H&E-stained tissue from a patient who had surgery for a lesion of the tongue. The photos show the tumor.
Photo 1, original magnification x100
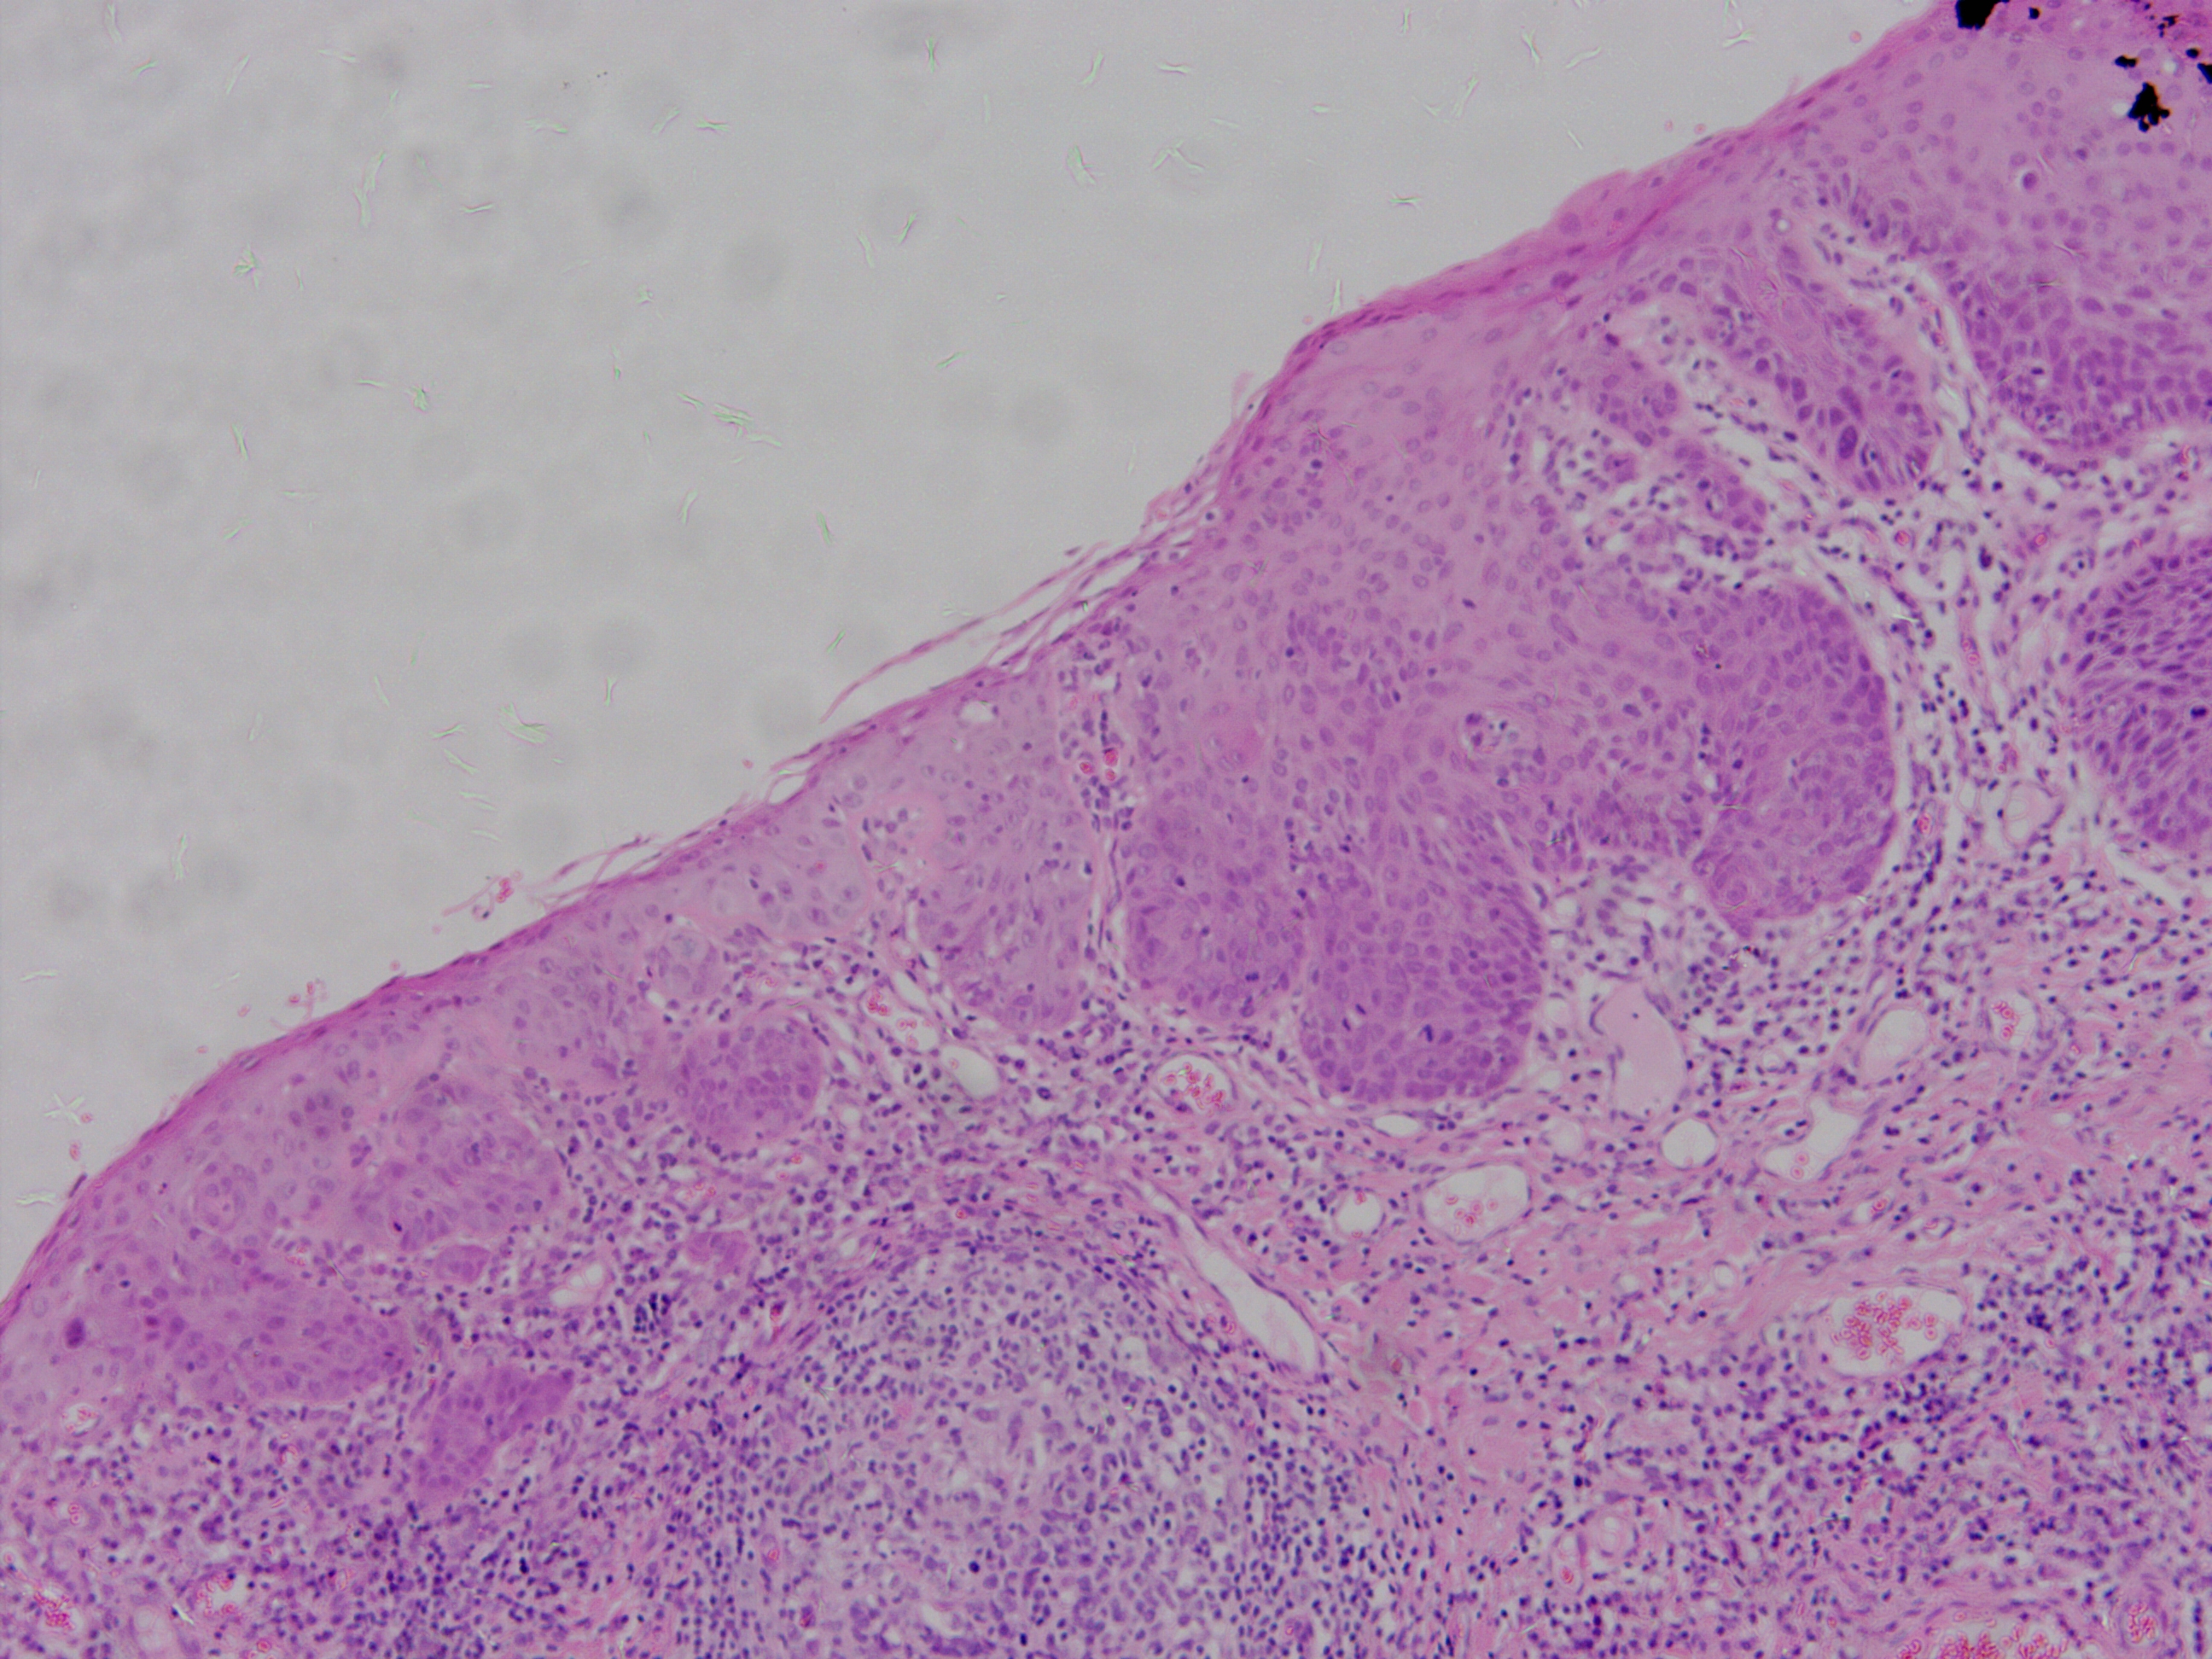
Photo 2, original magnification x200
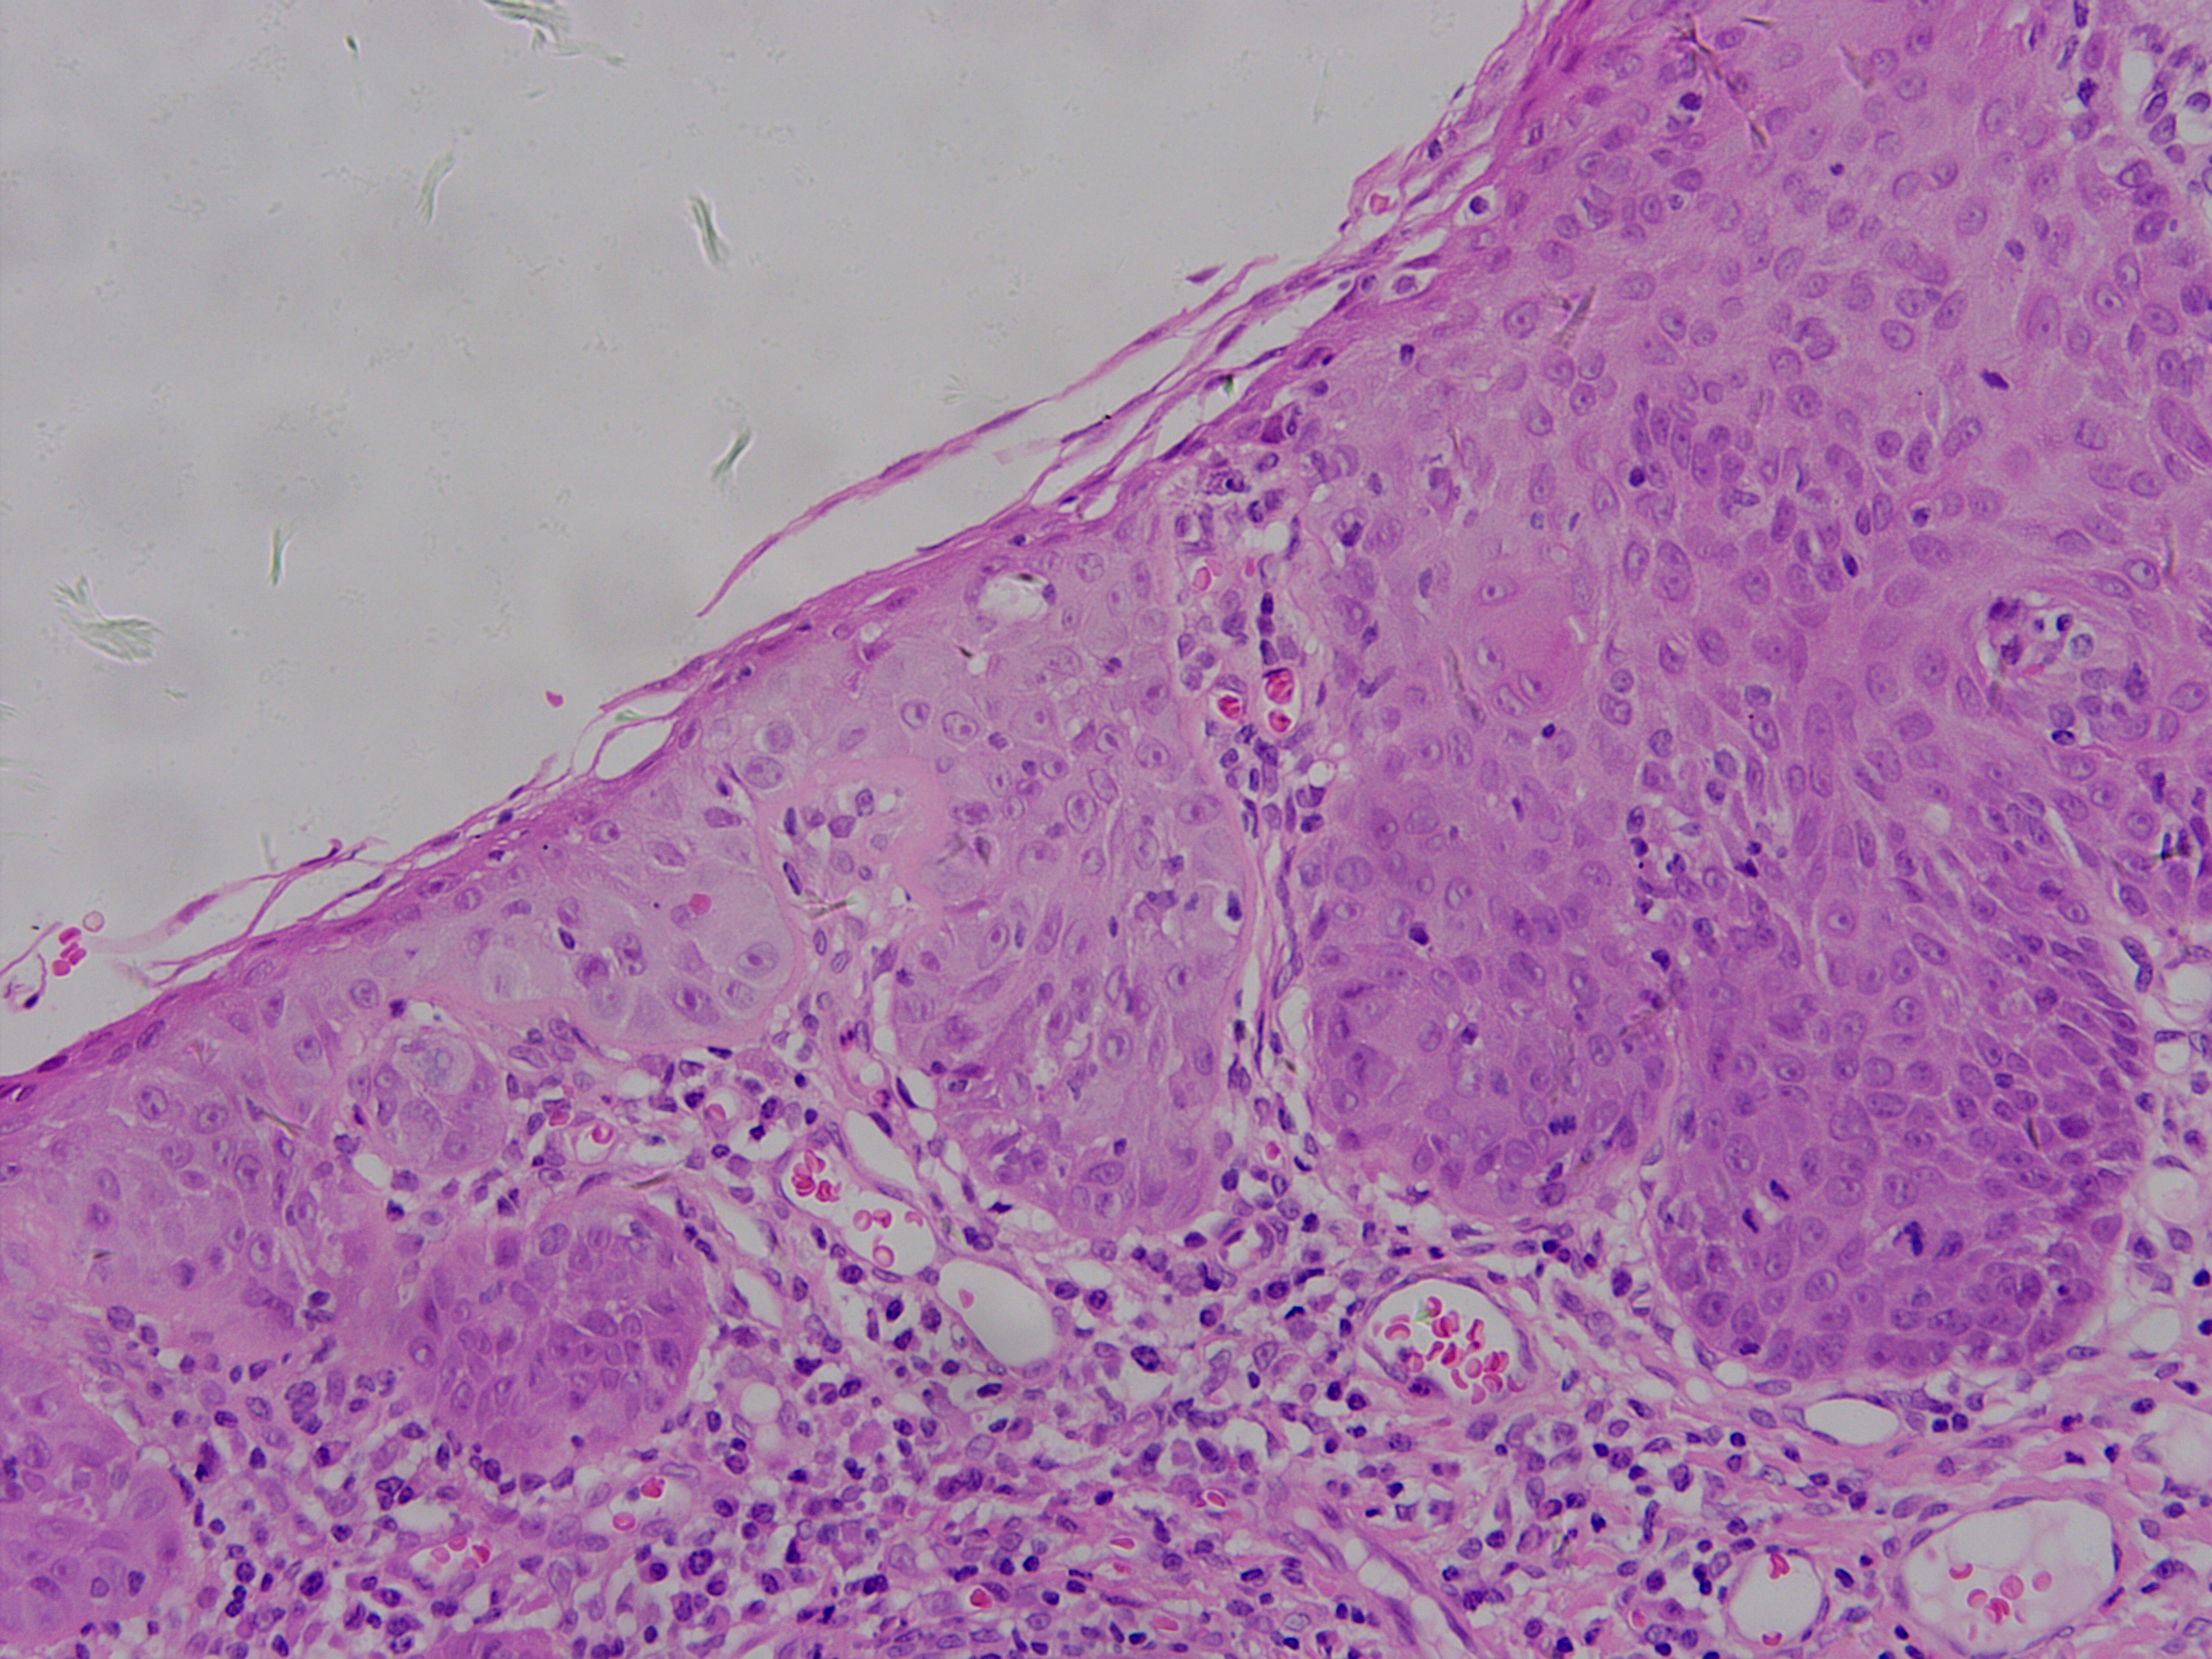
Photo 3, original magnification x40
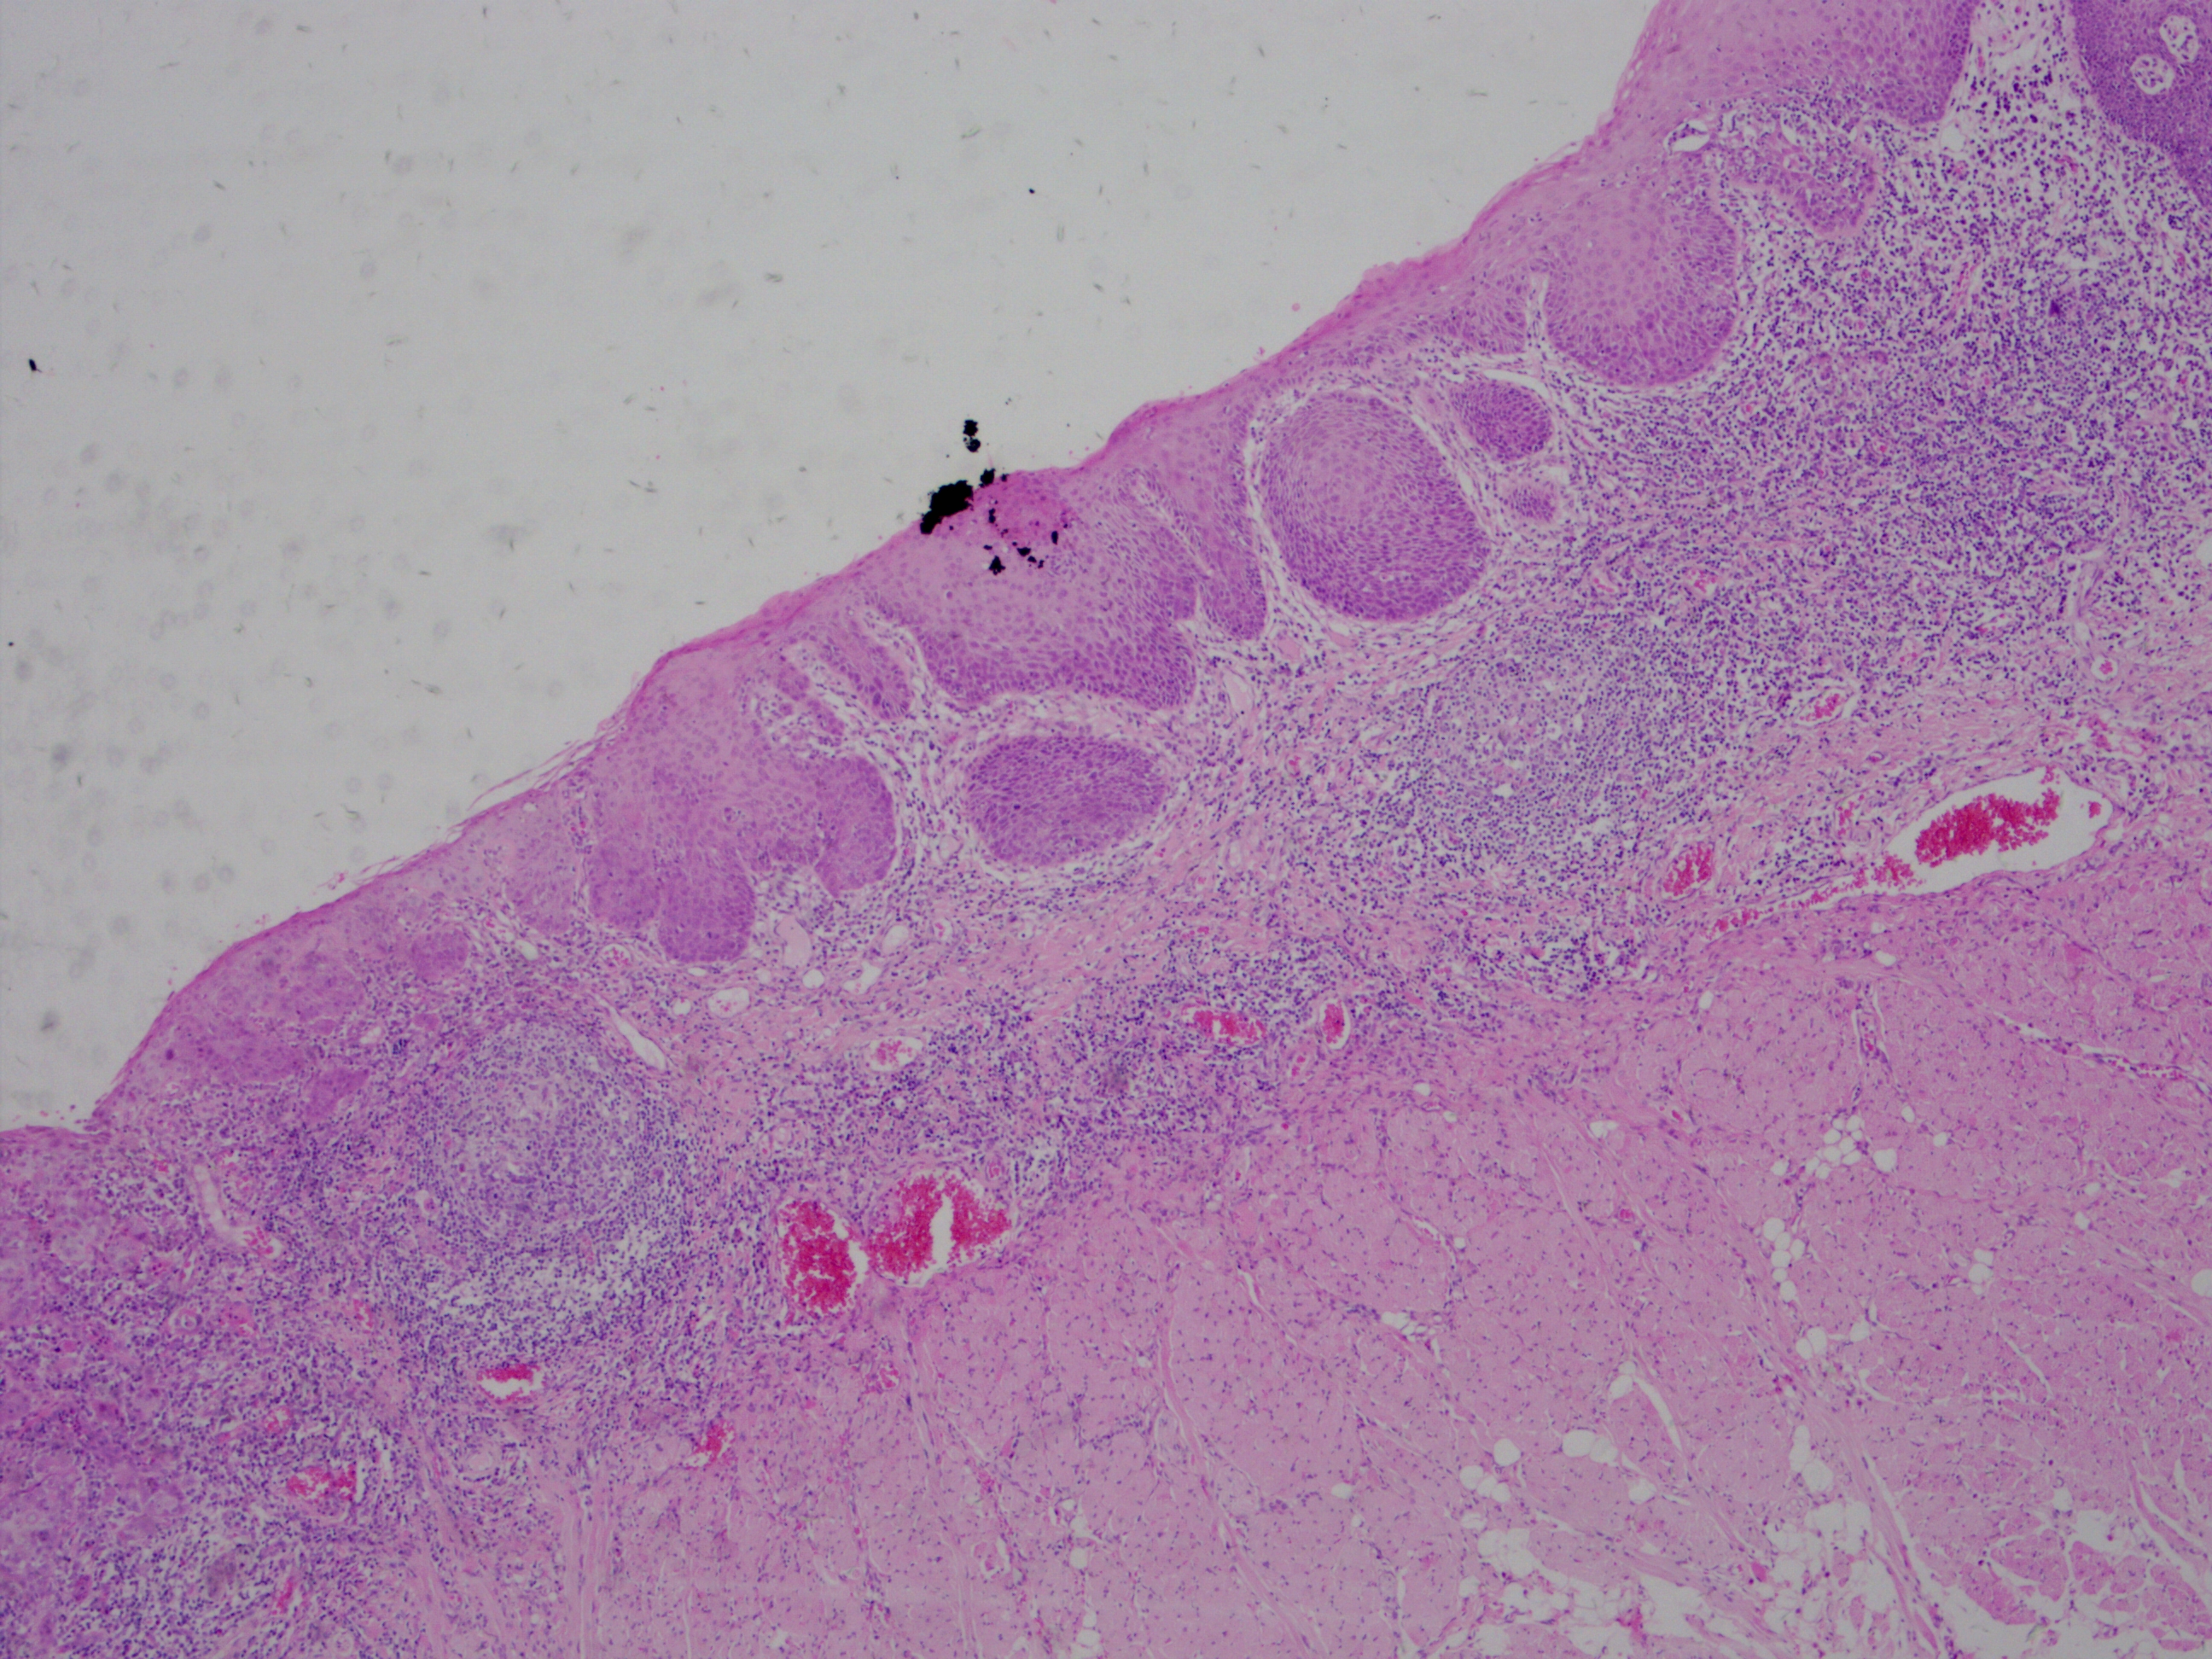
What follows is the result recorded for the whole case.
{"diagnosis": "squamous cell carcinoma", "differentiation": "well differentiated"}